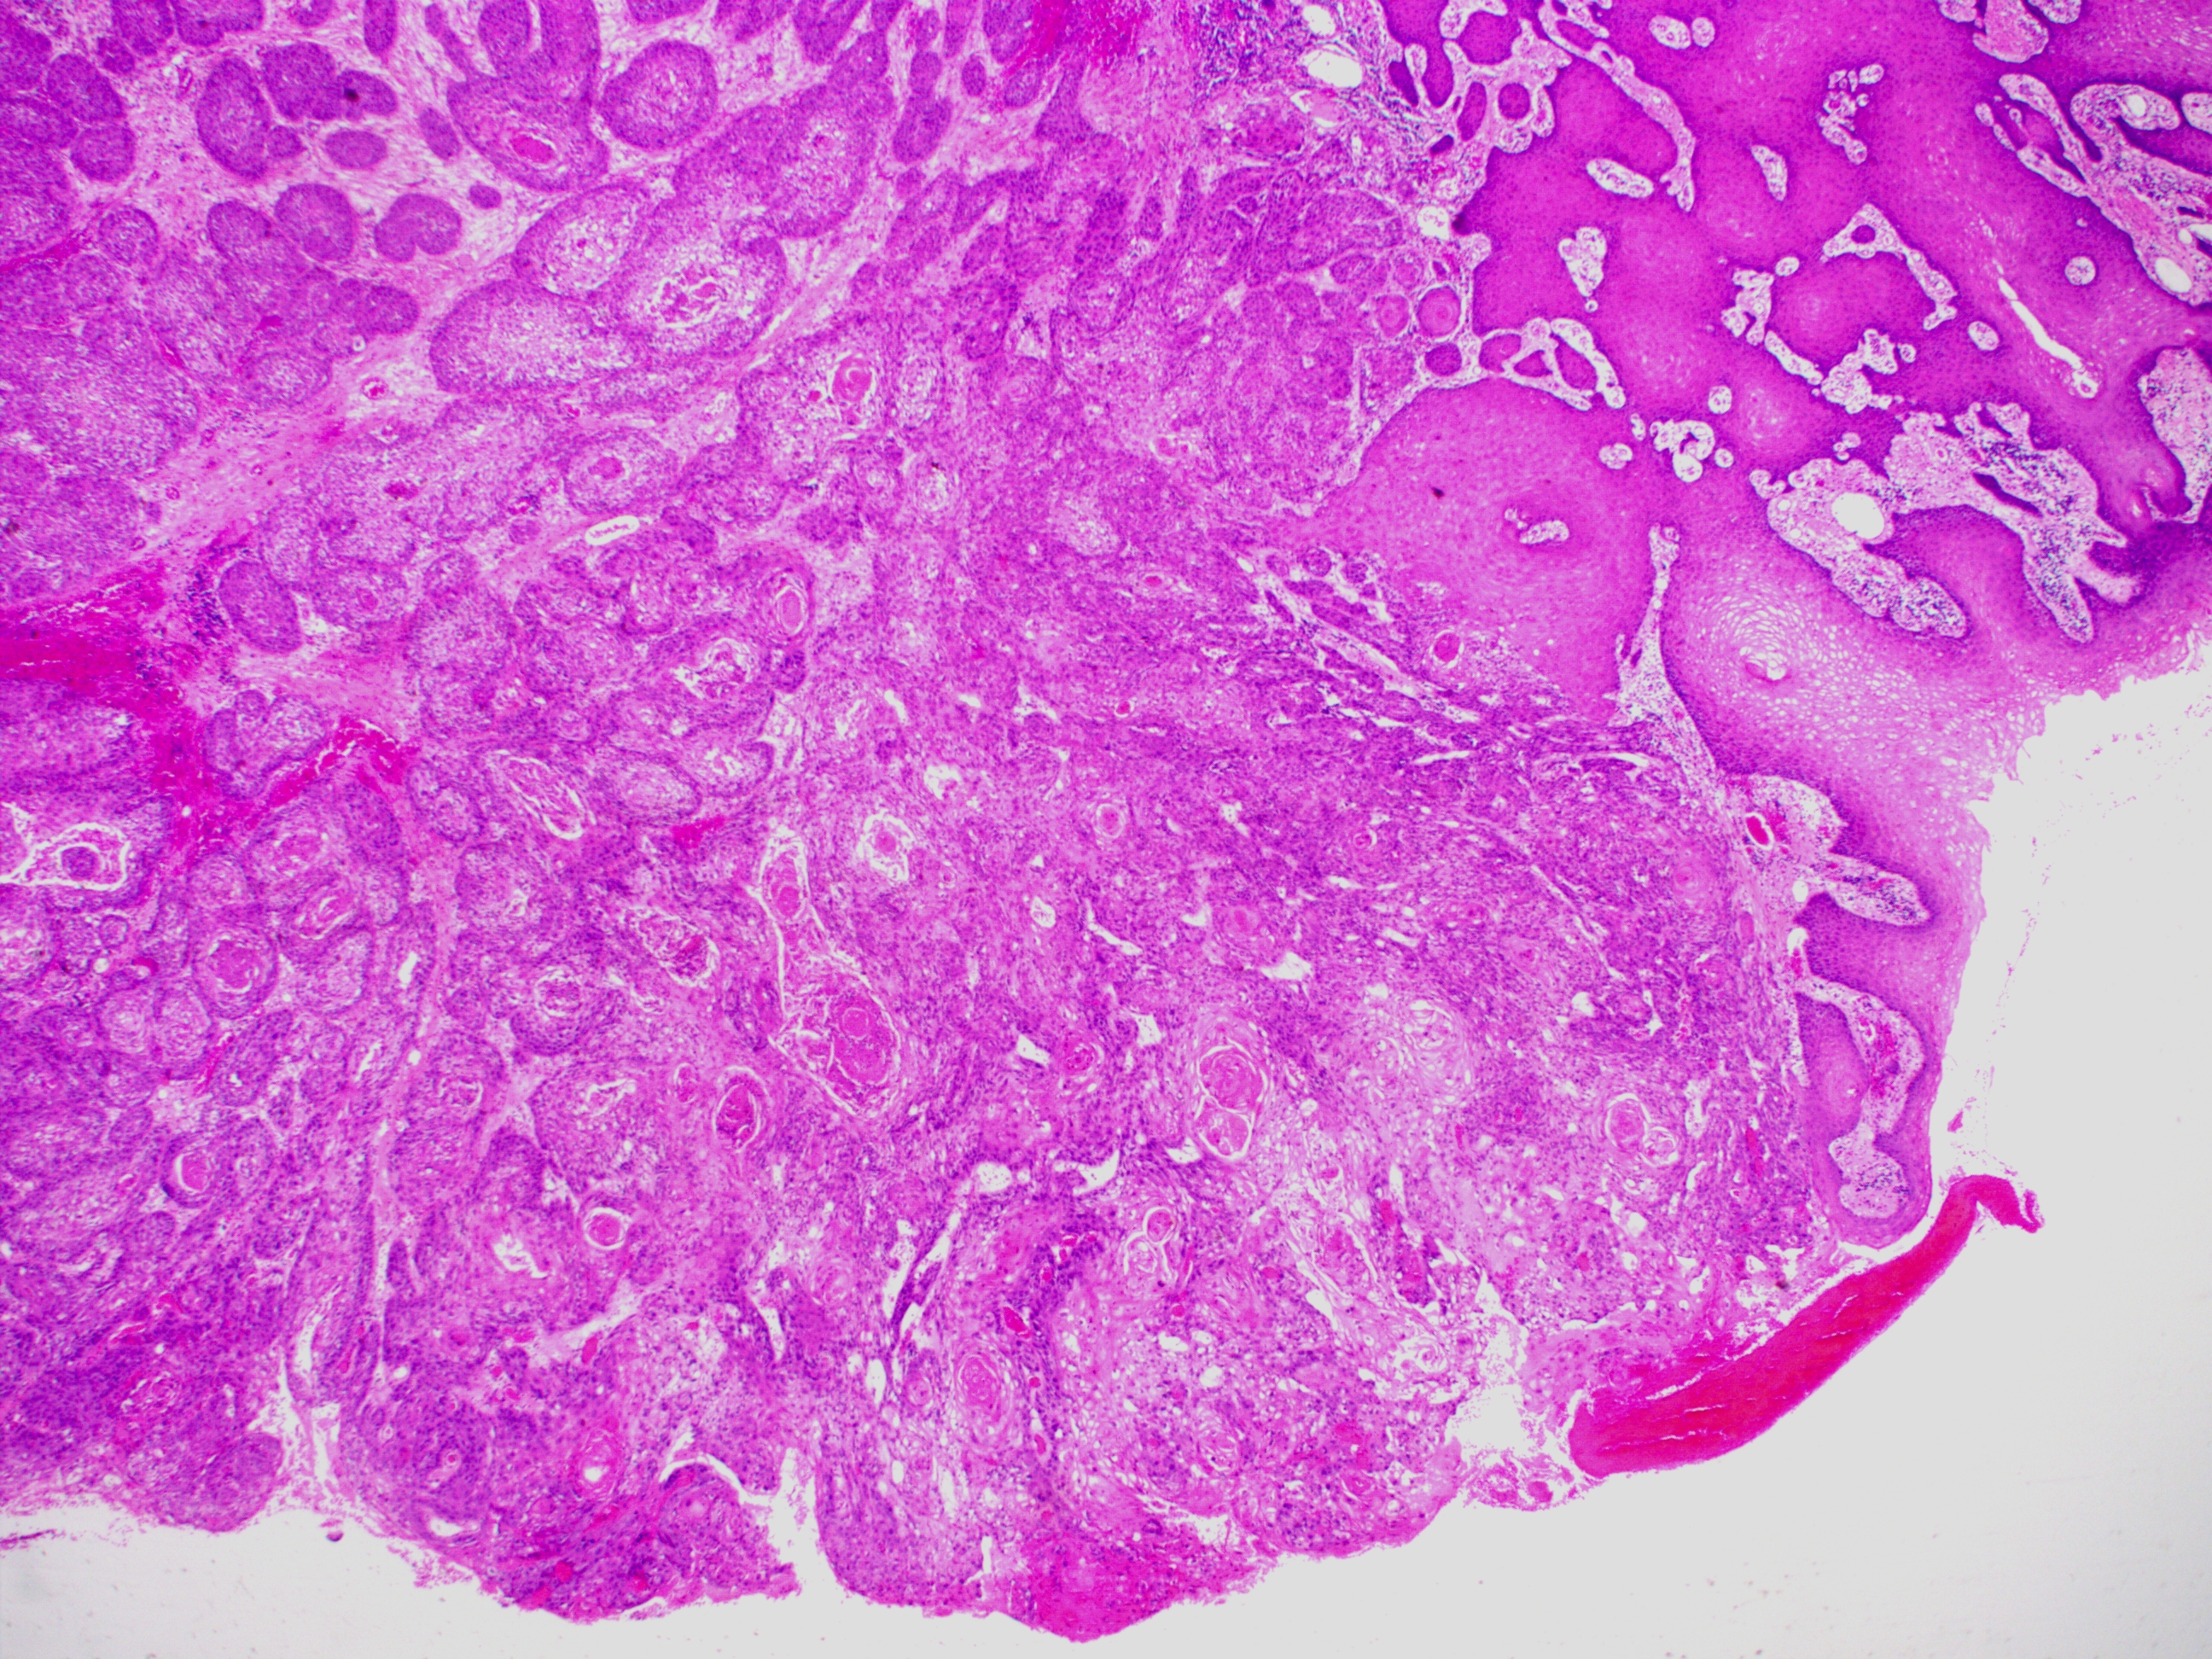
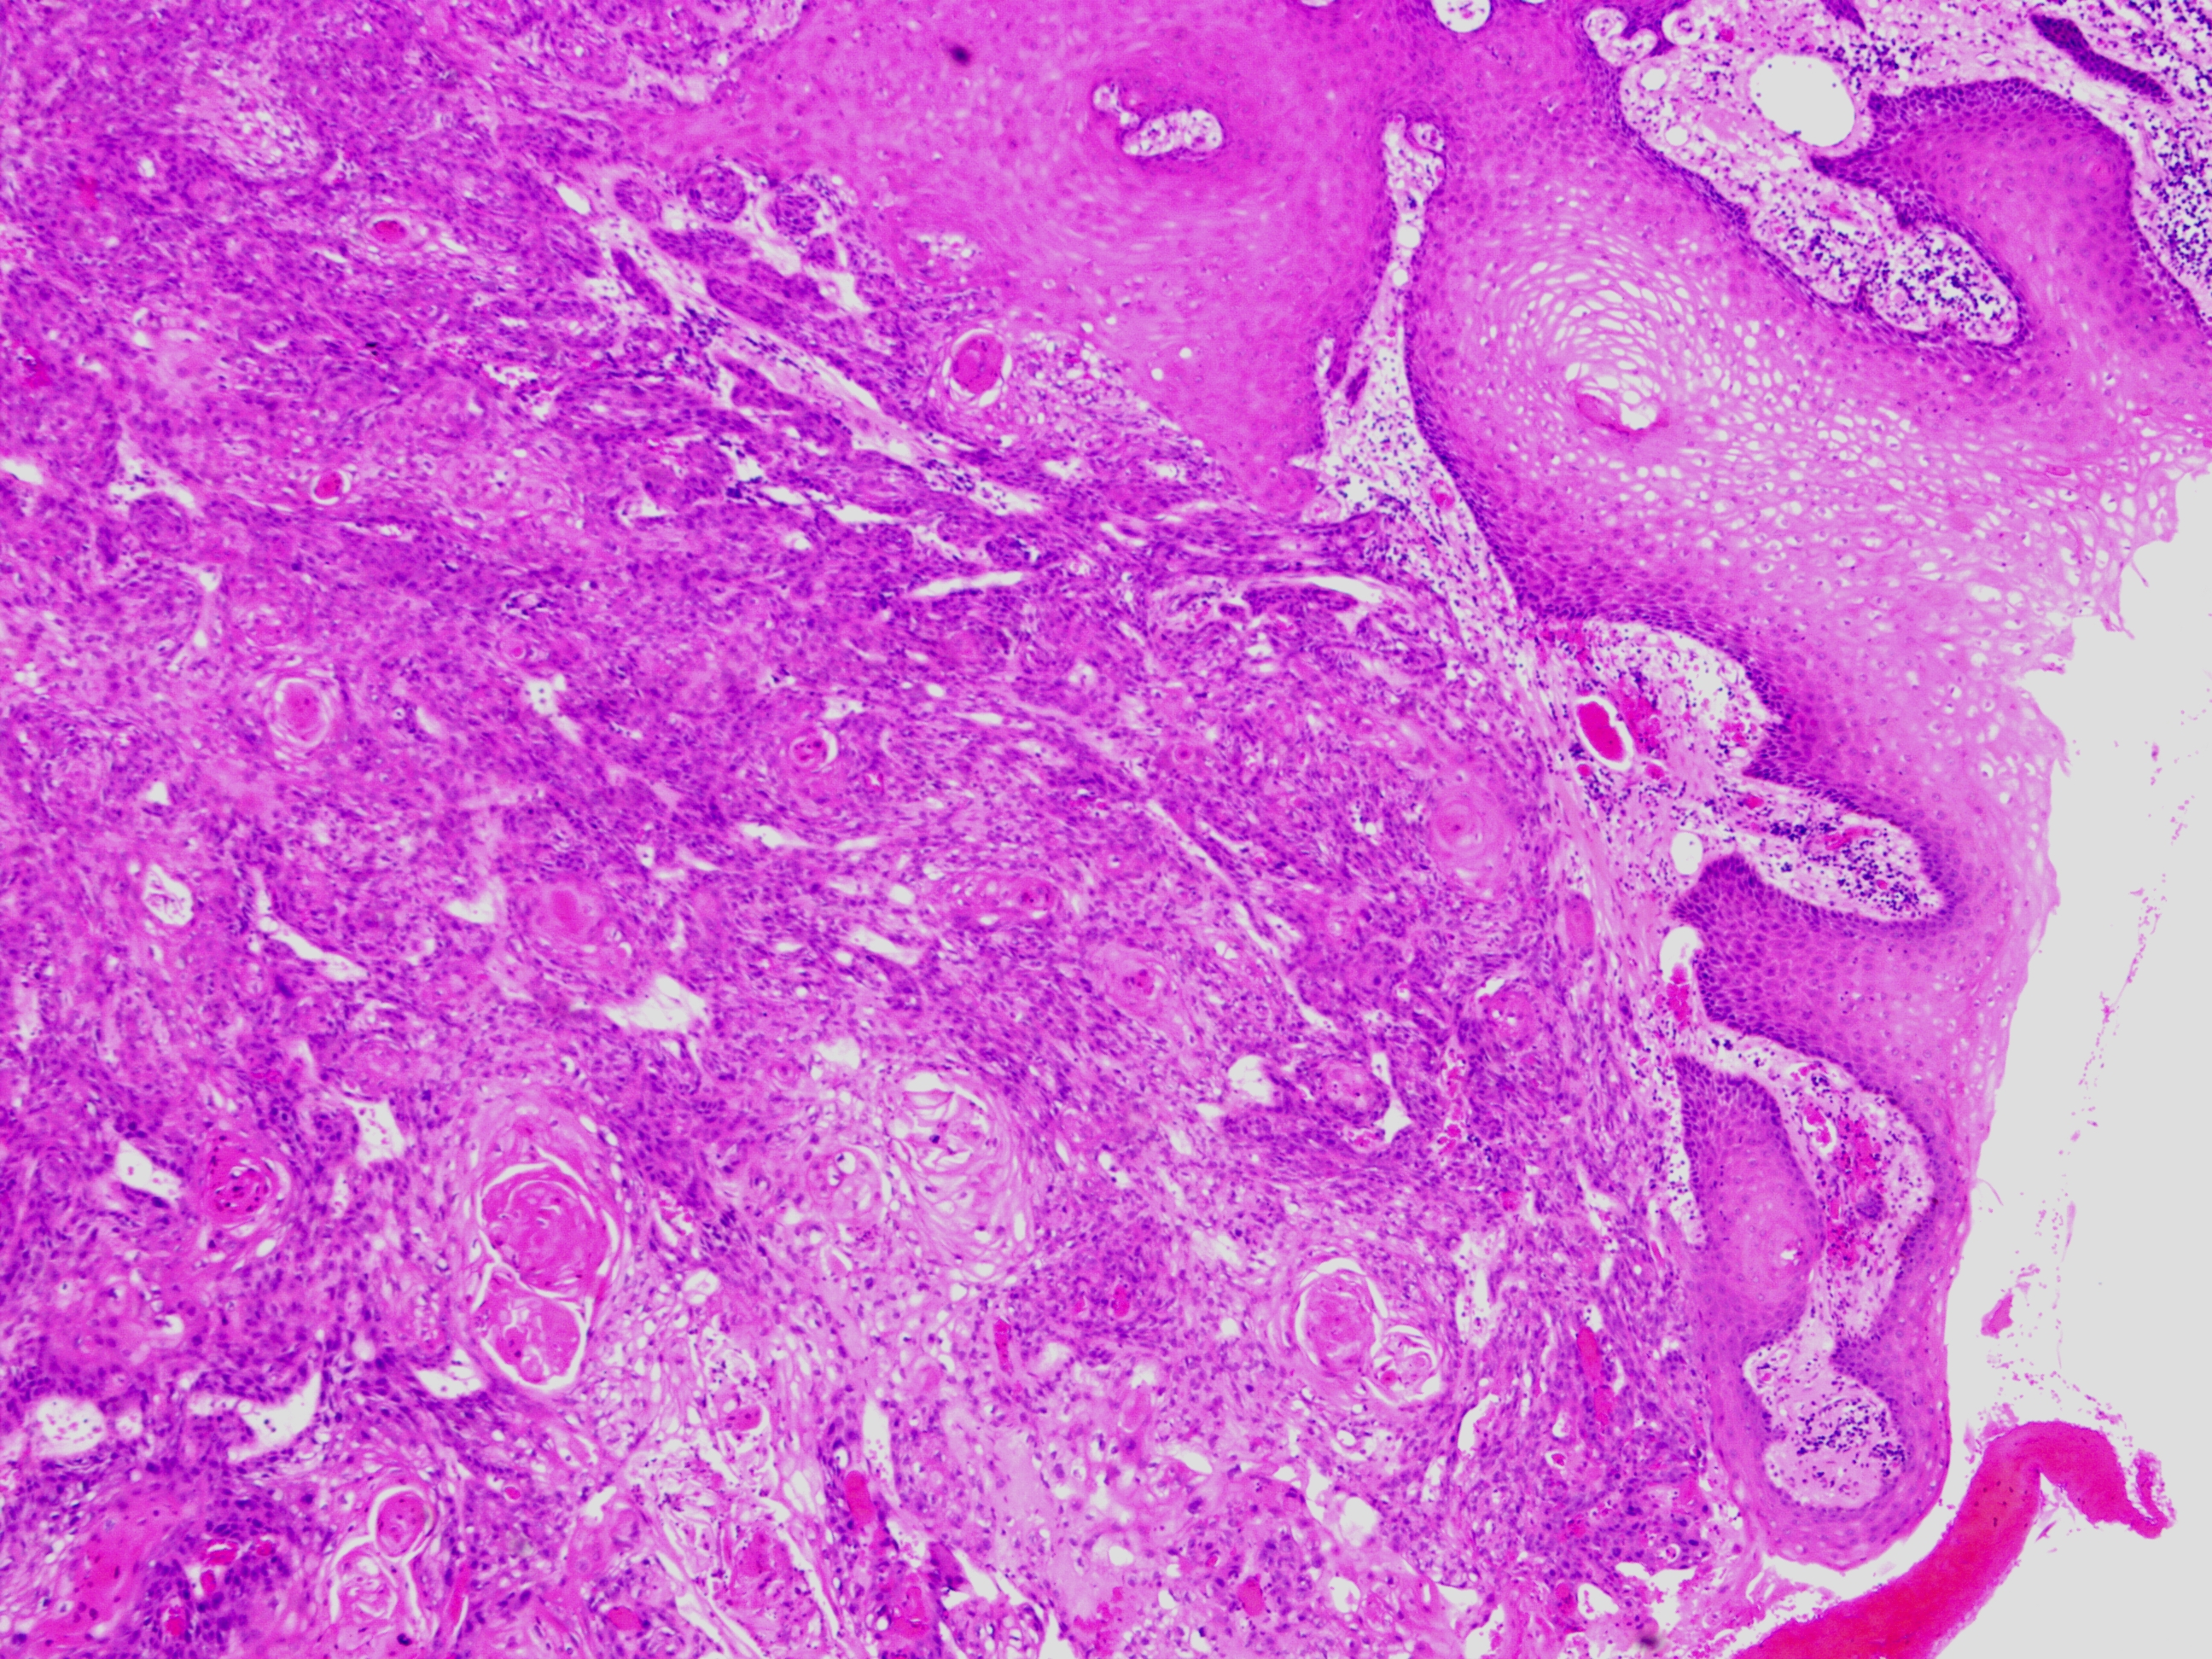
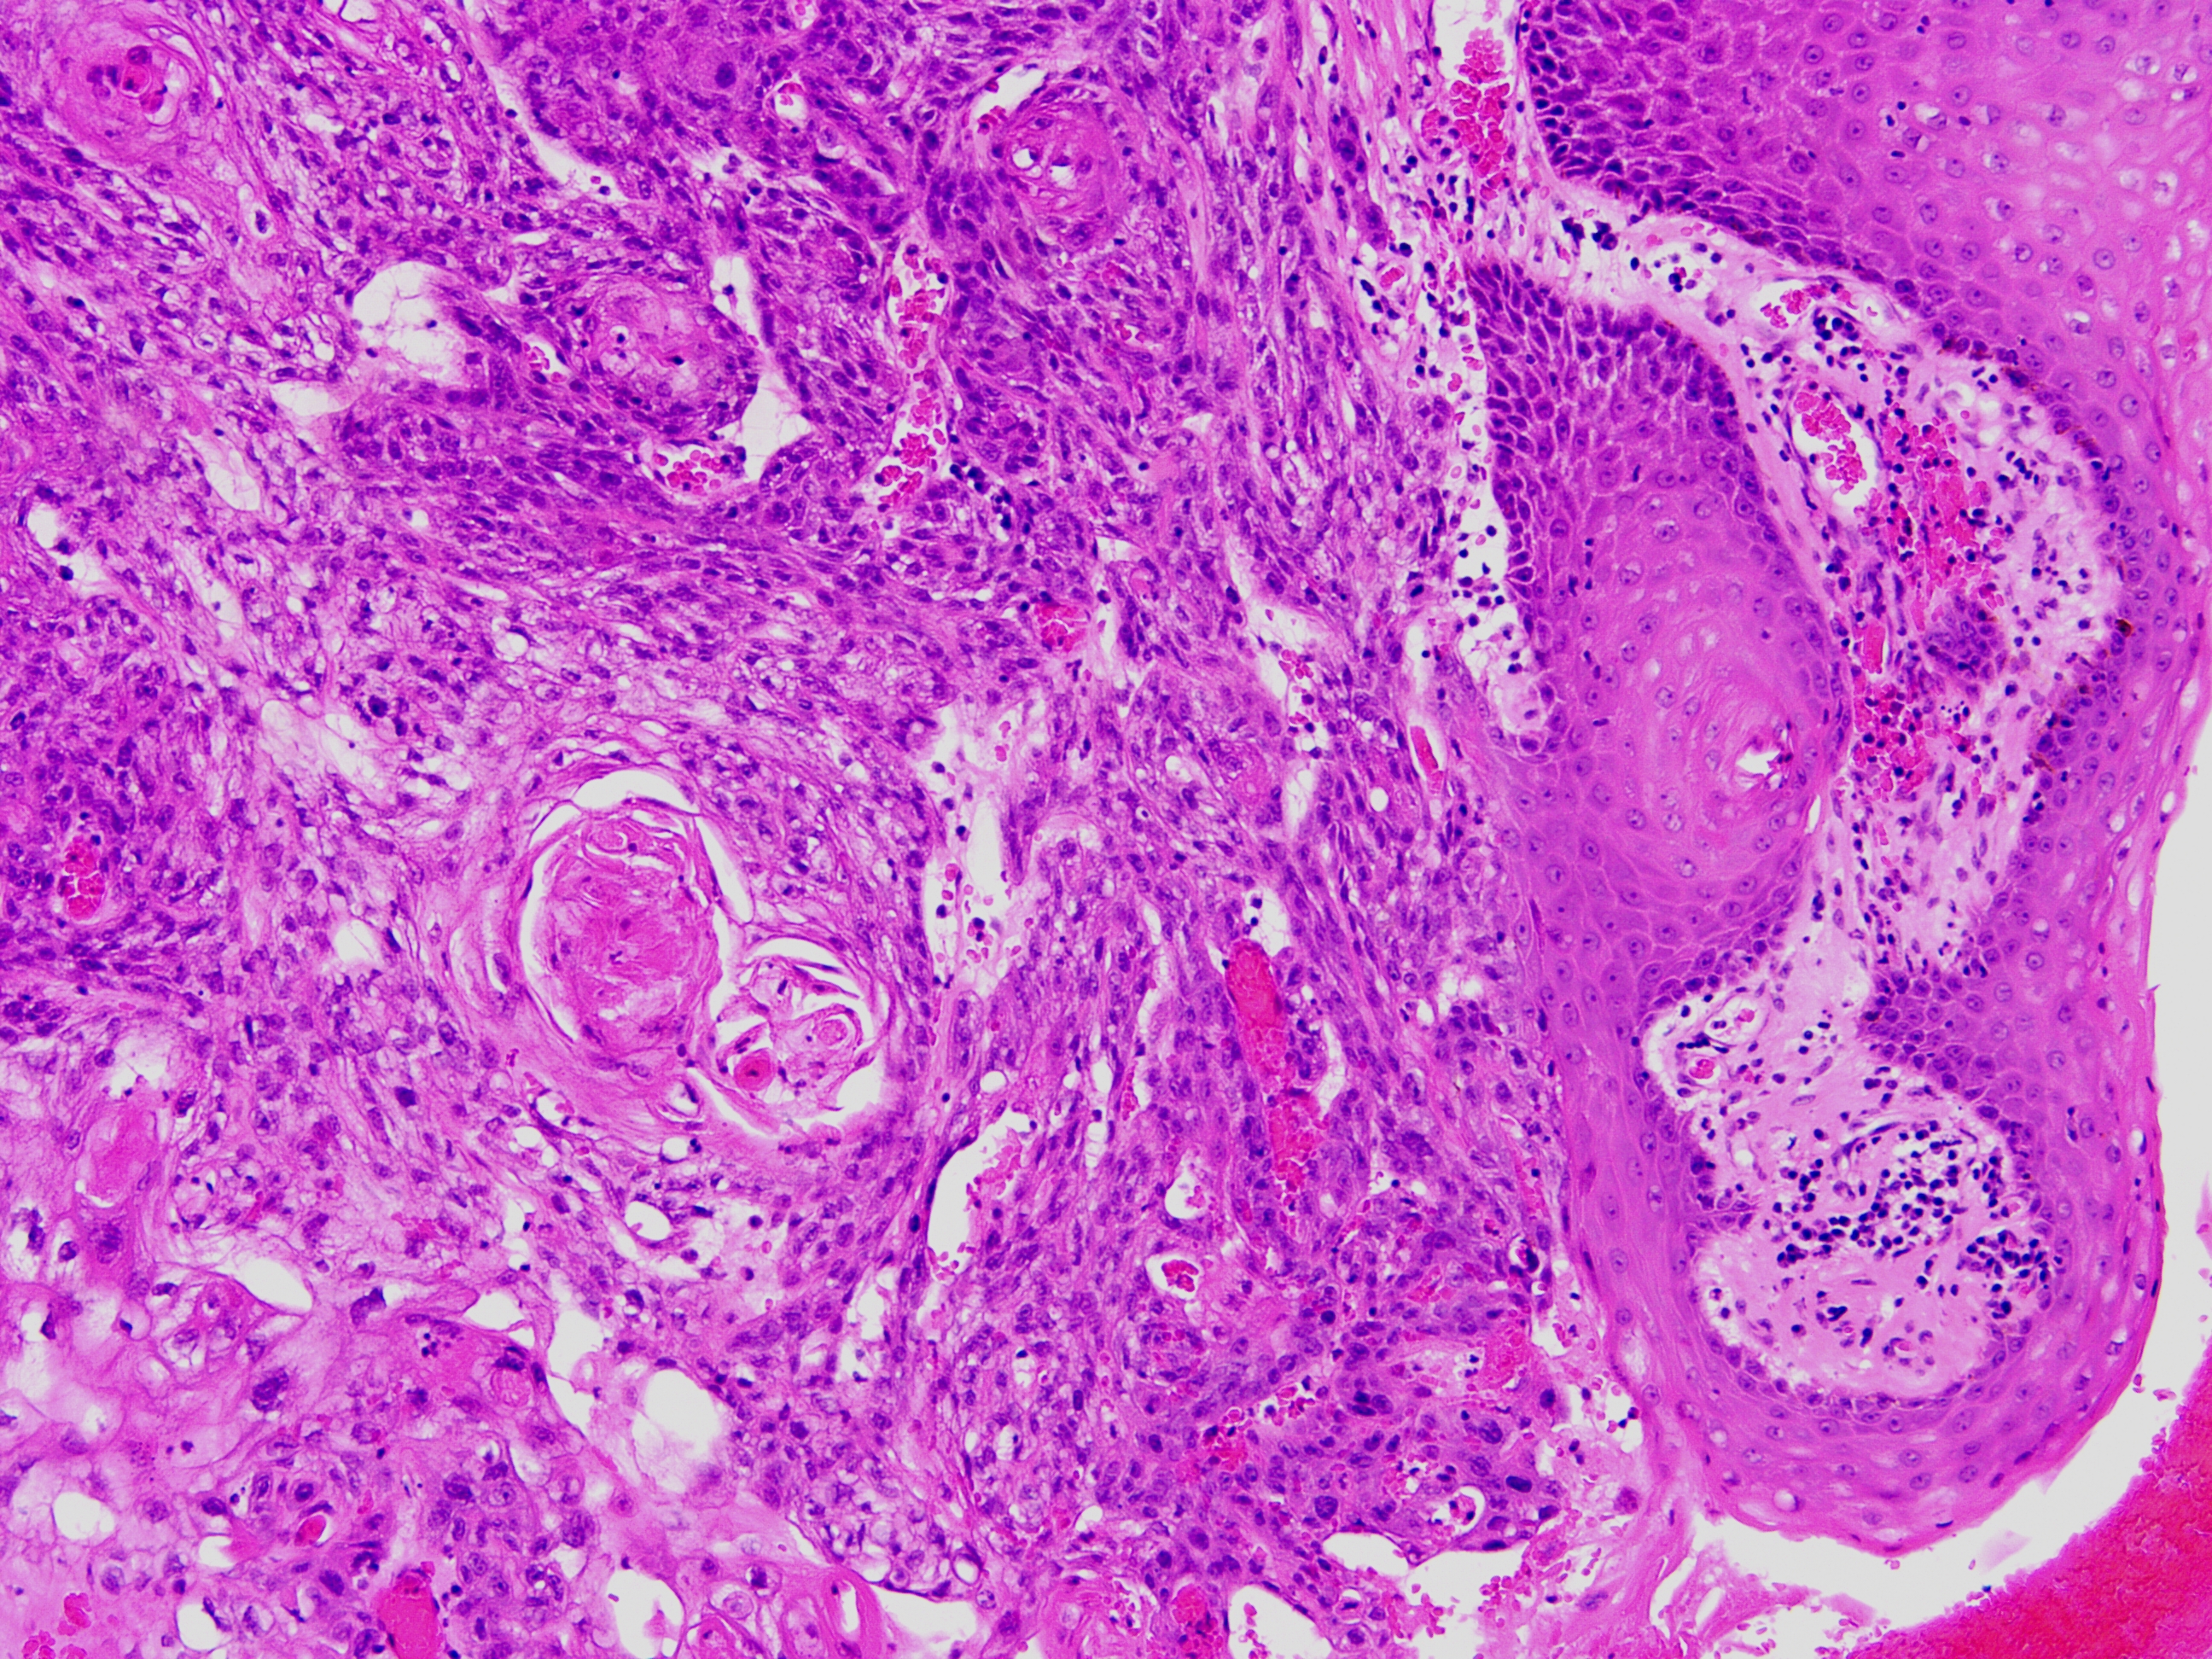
Three views of one area using 2x, 4x and 10x objectives, in that order: a lesion removed from the oropharynx or palate, stained with H&E, showing the lesion.
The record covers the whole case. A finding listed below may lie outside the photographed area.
{
  "diagnosis": "squamous cell carcinoma",
  "differentiation": "moderately differentiated",
  "recorded_in_chart": {
    "perineural_invasion": false,
    "vascular_invasion": false,
    "lymph_node_metastasis": false,
    "surgical_margin": "negative"
  }
}